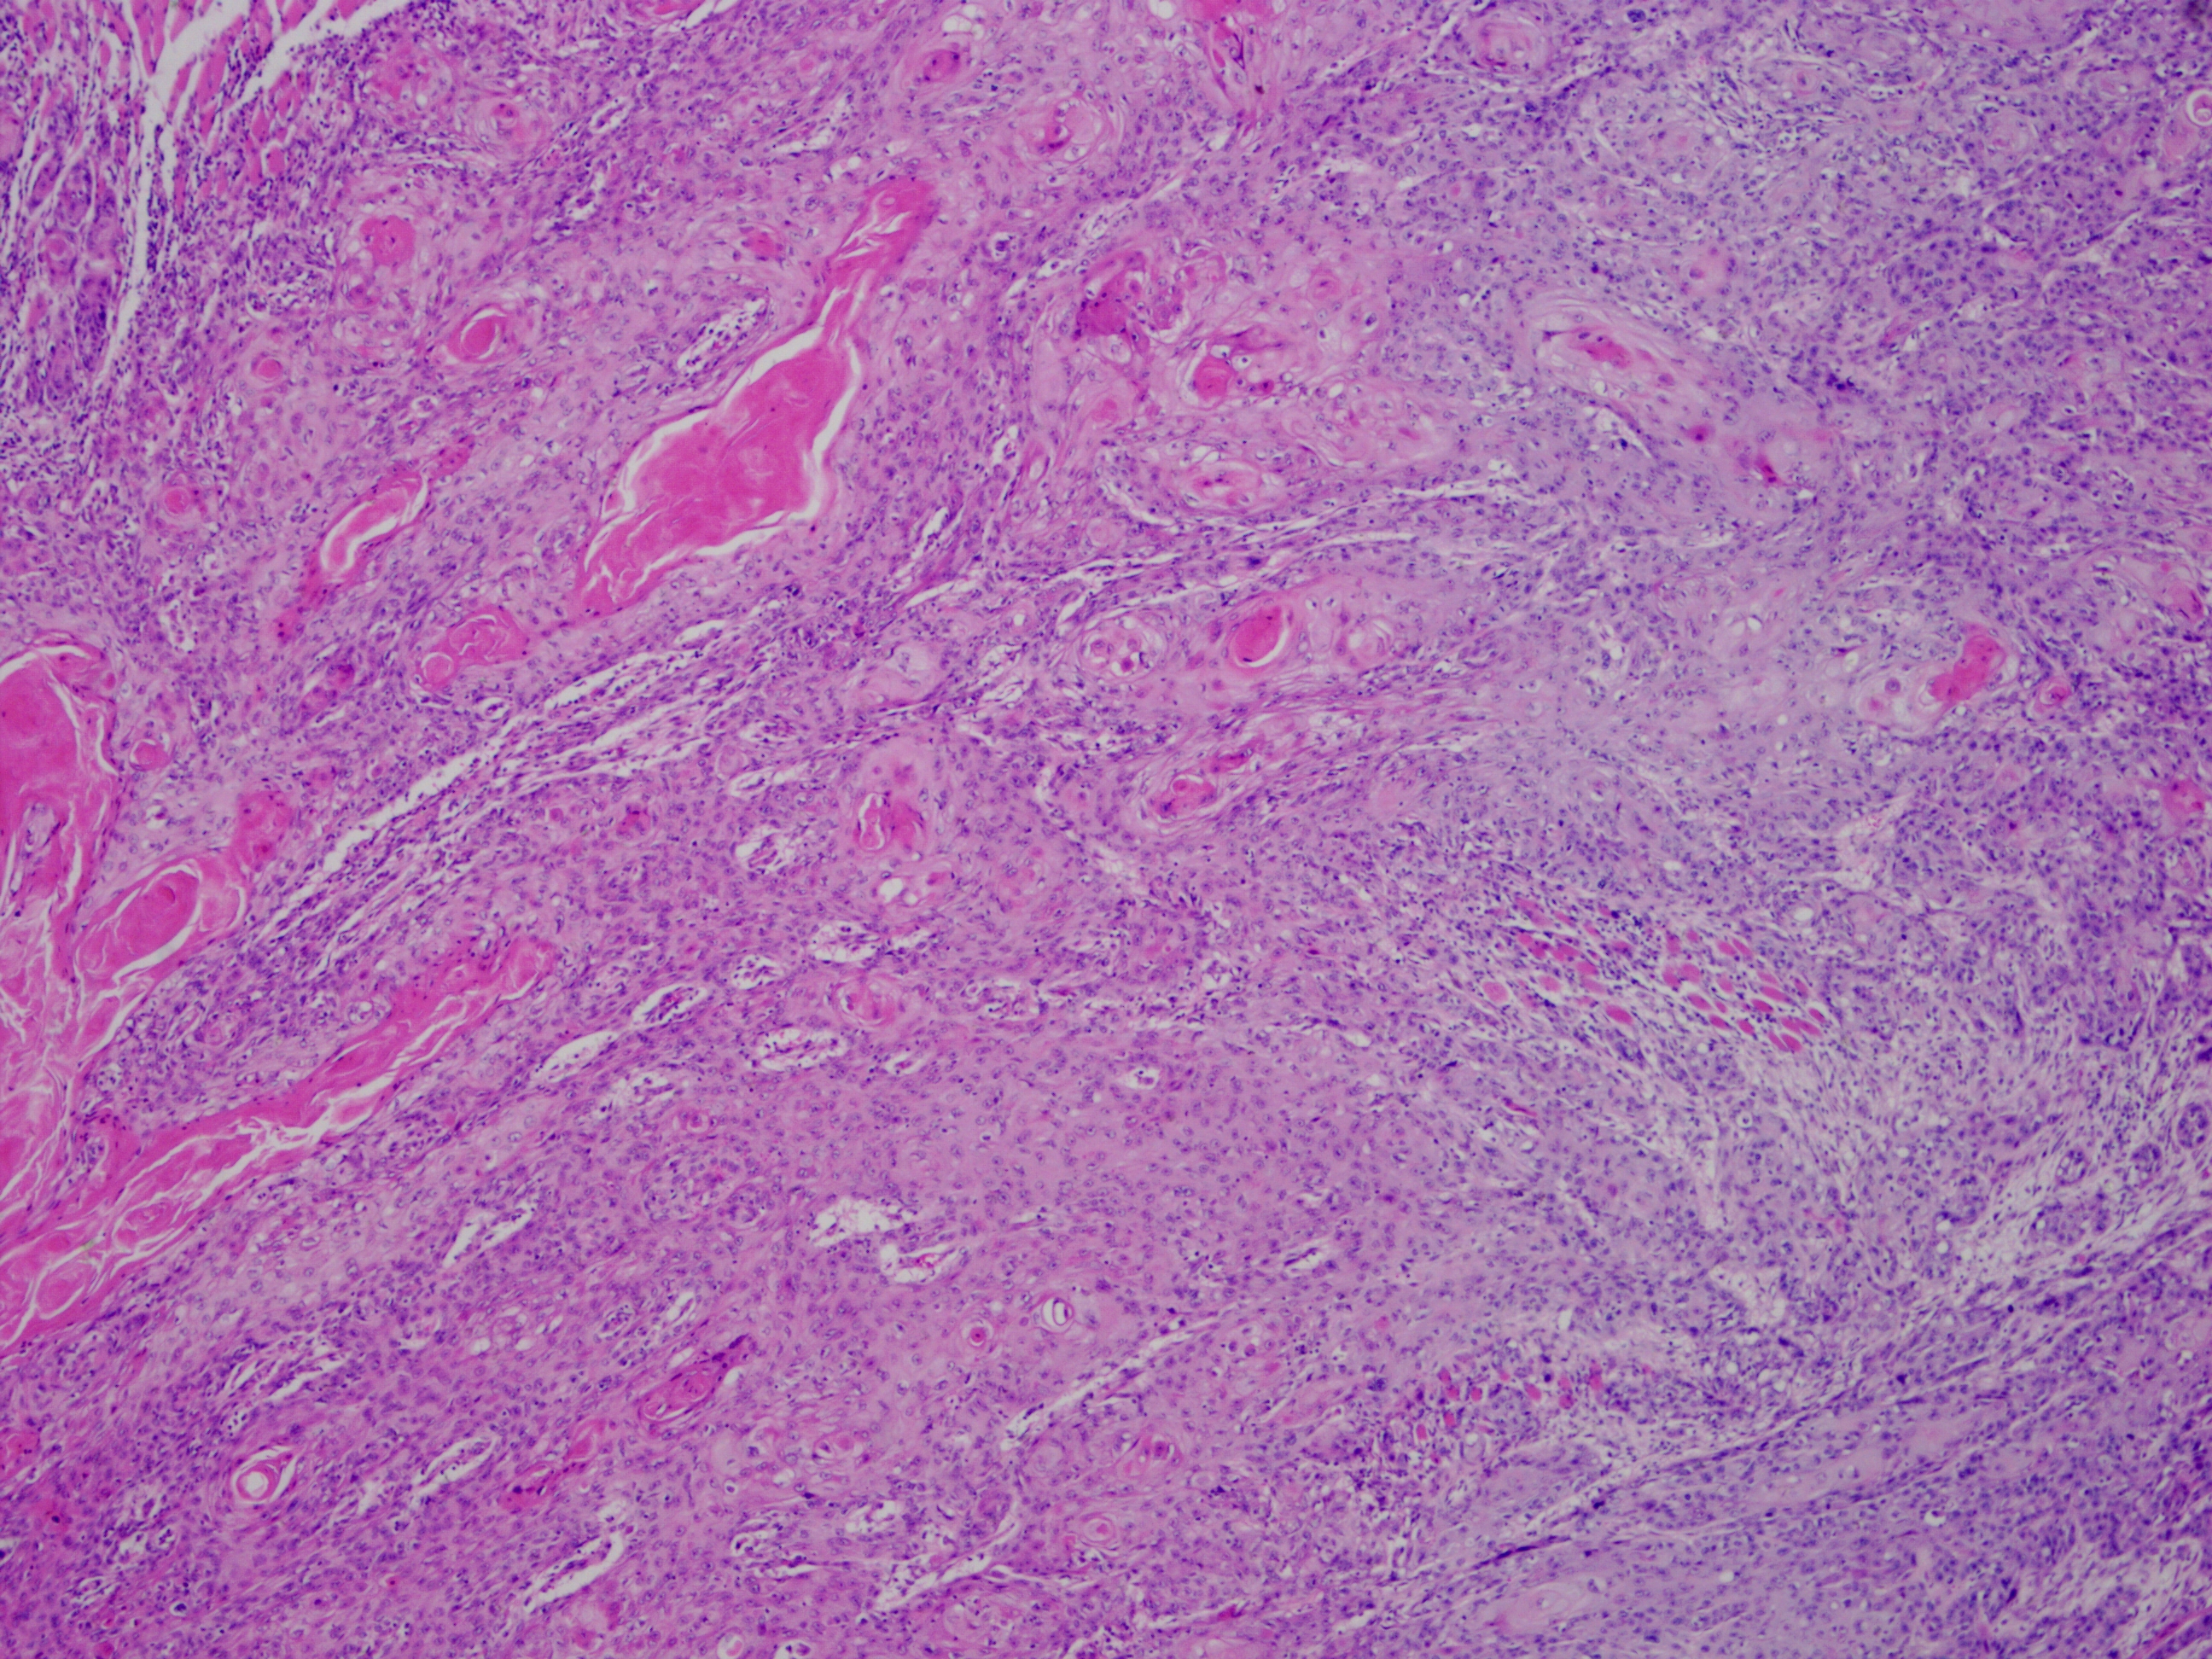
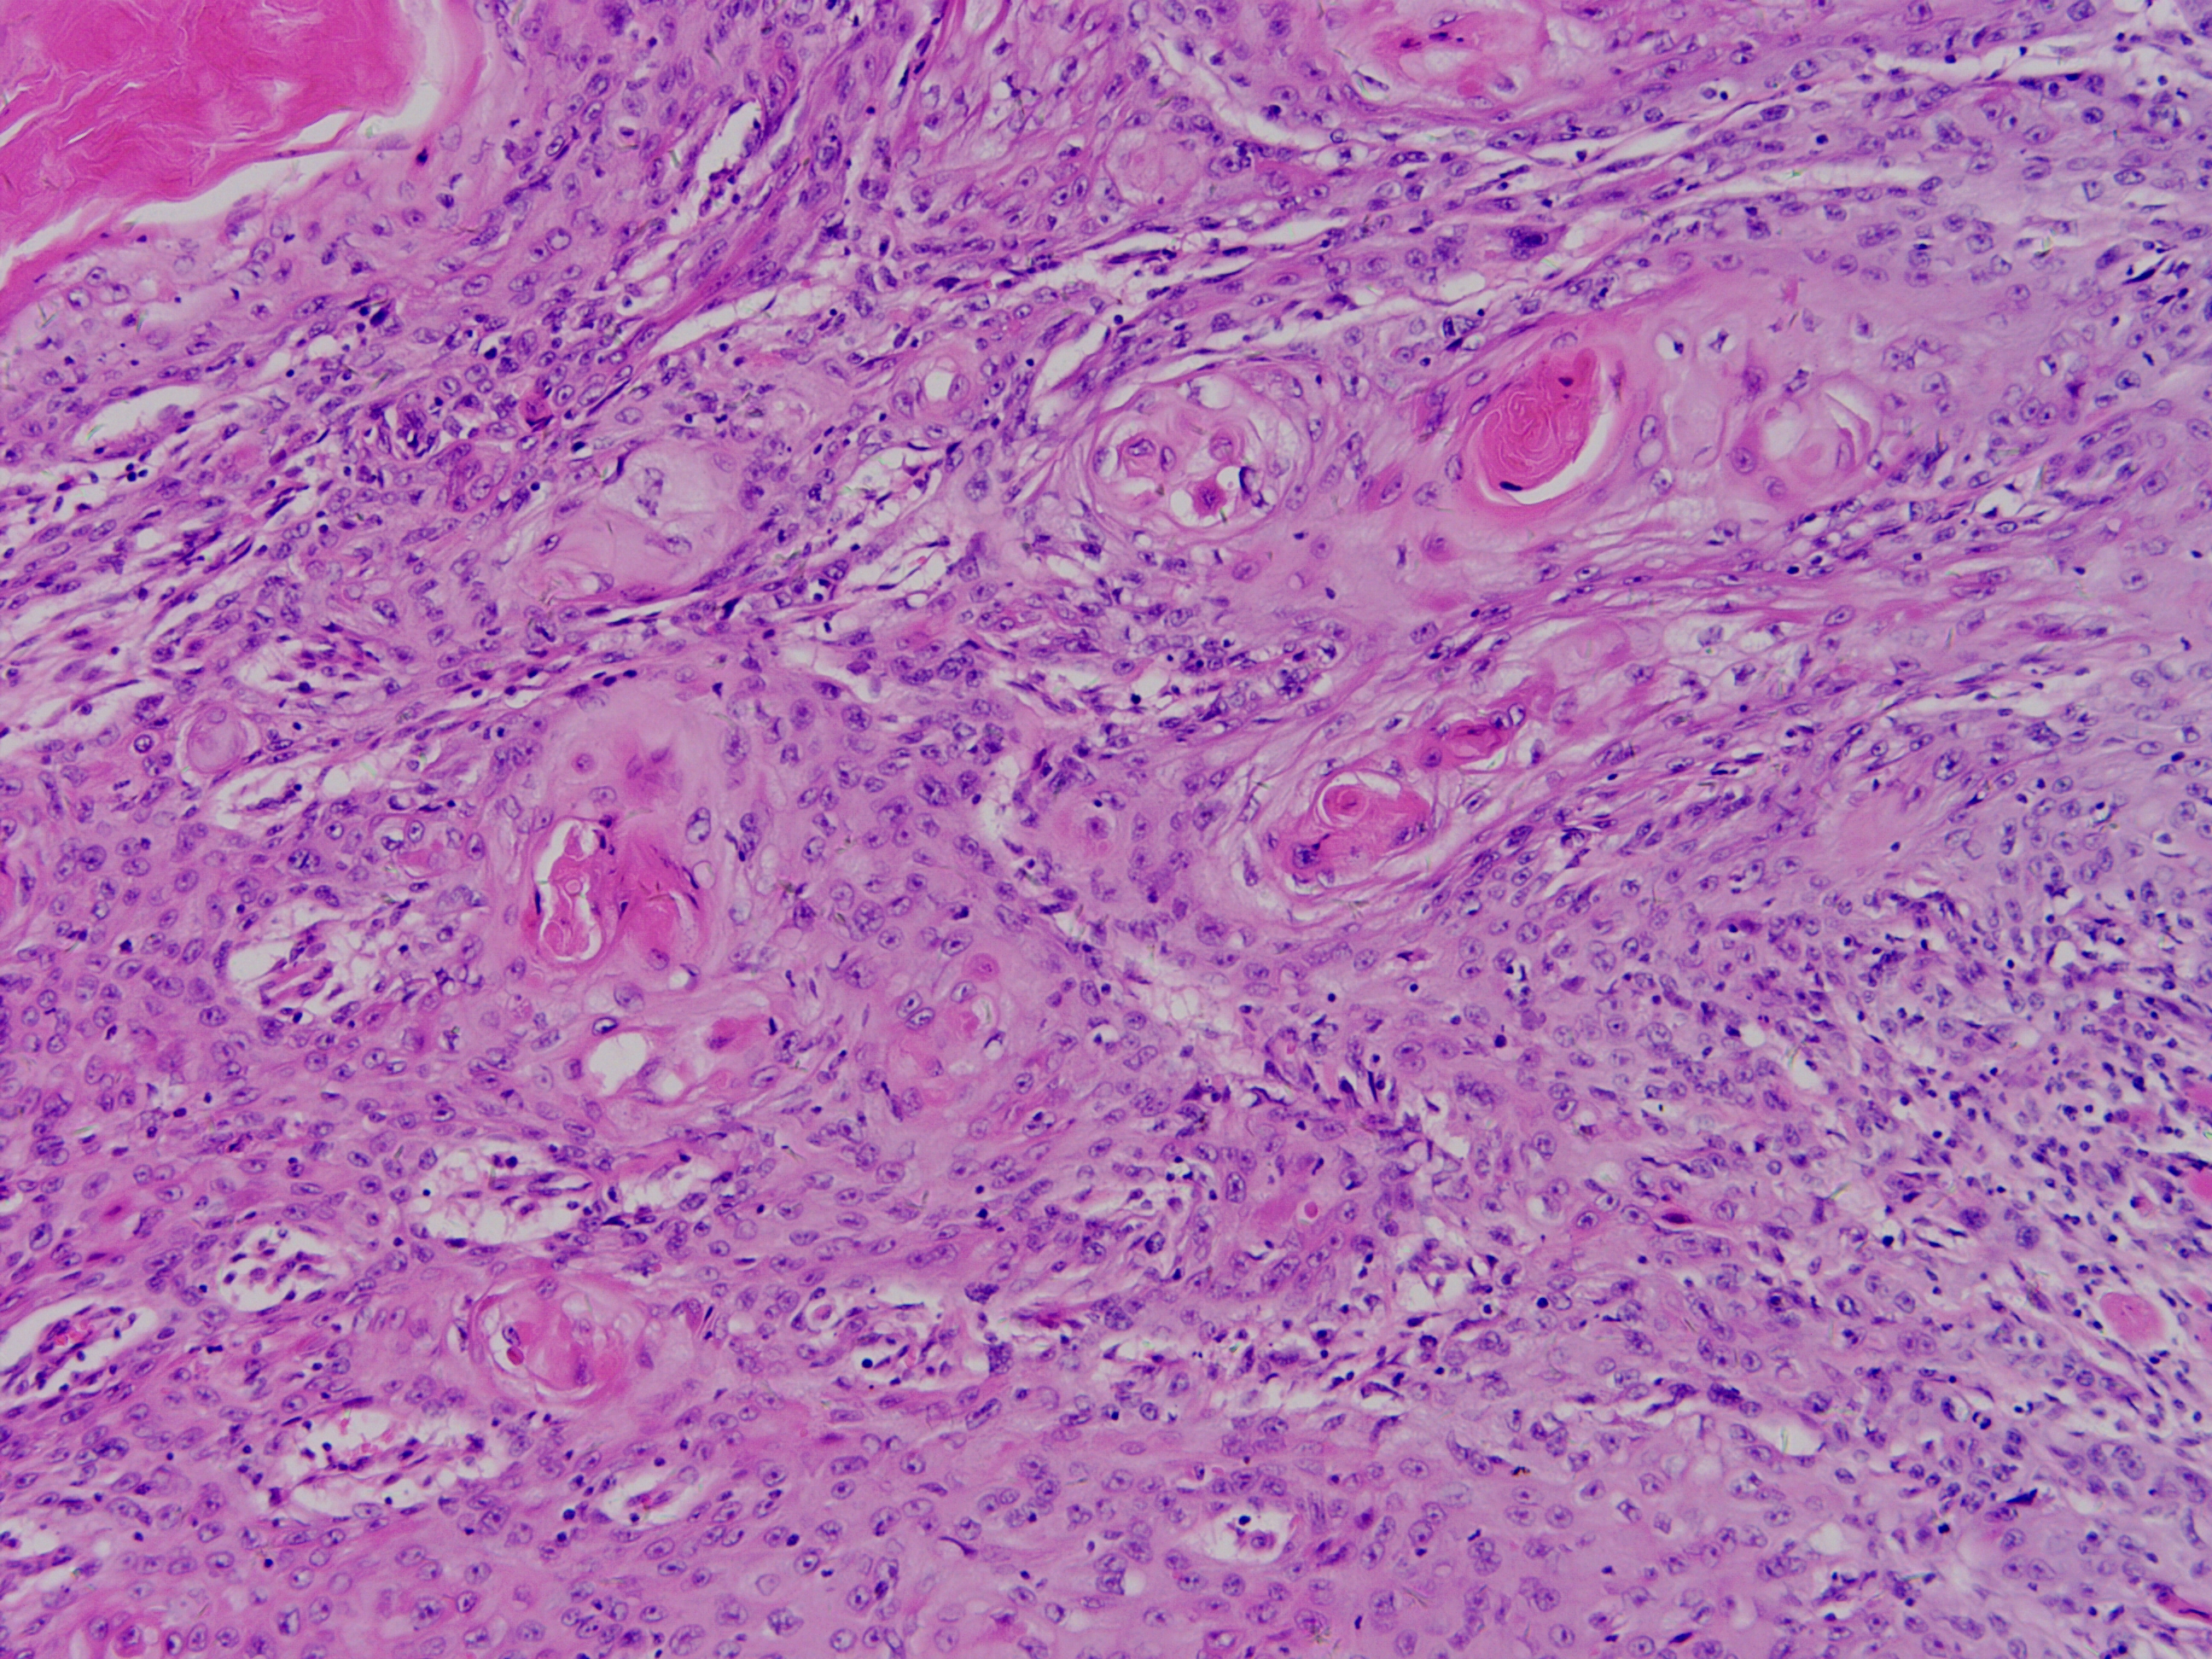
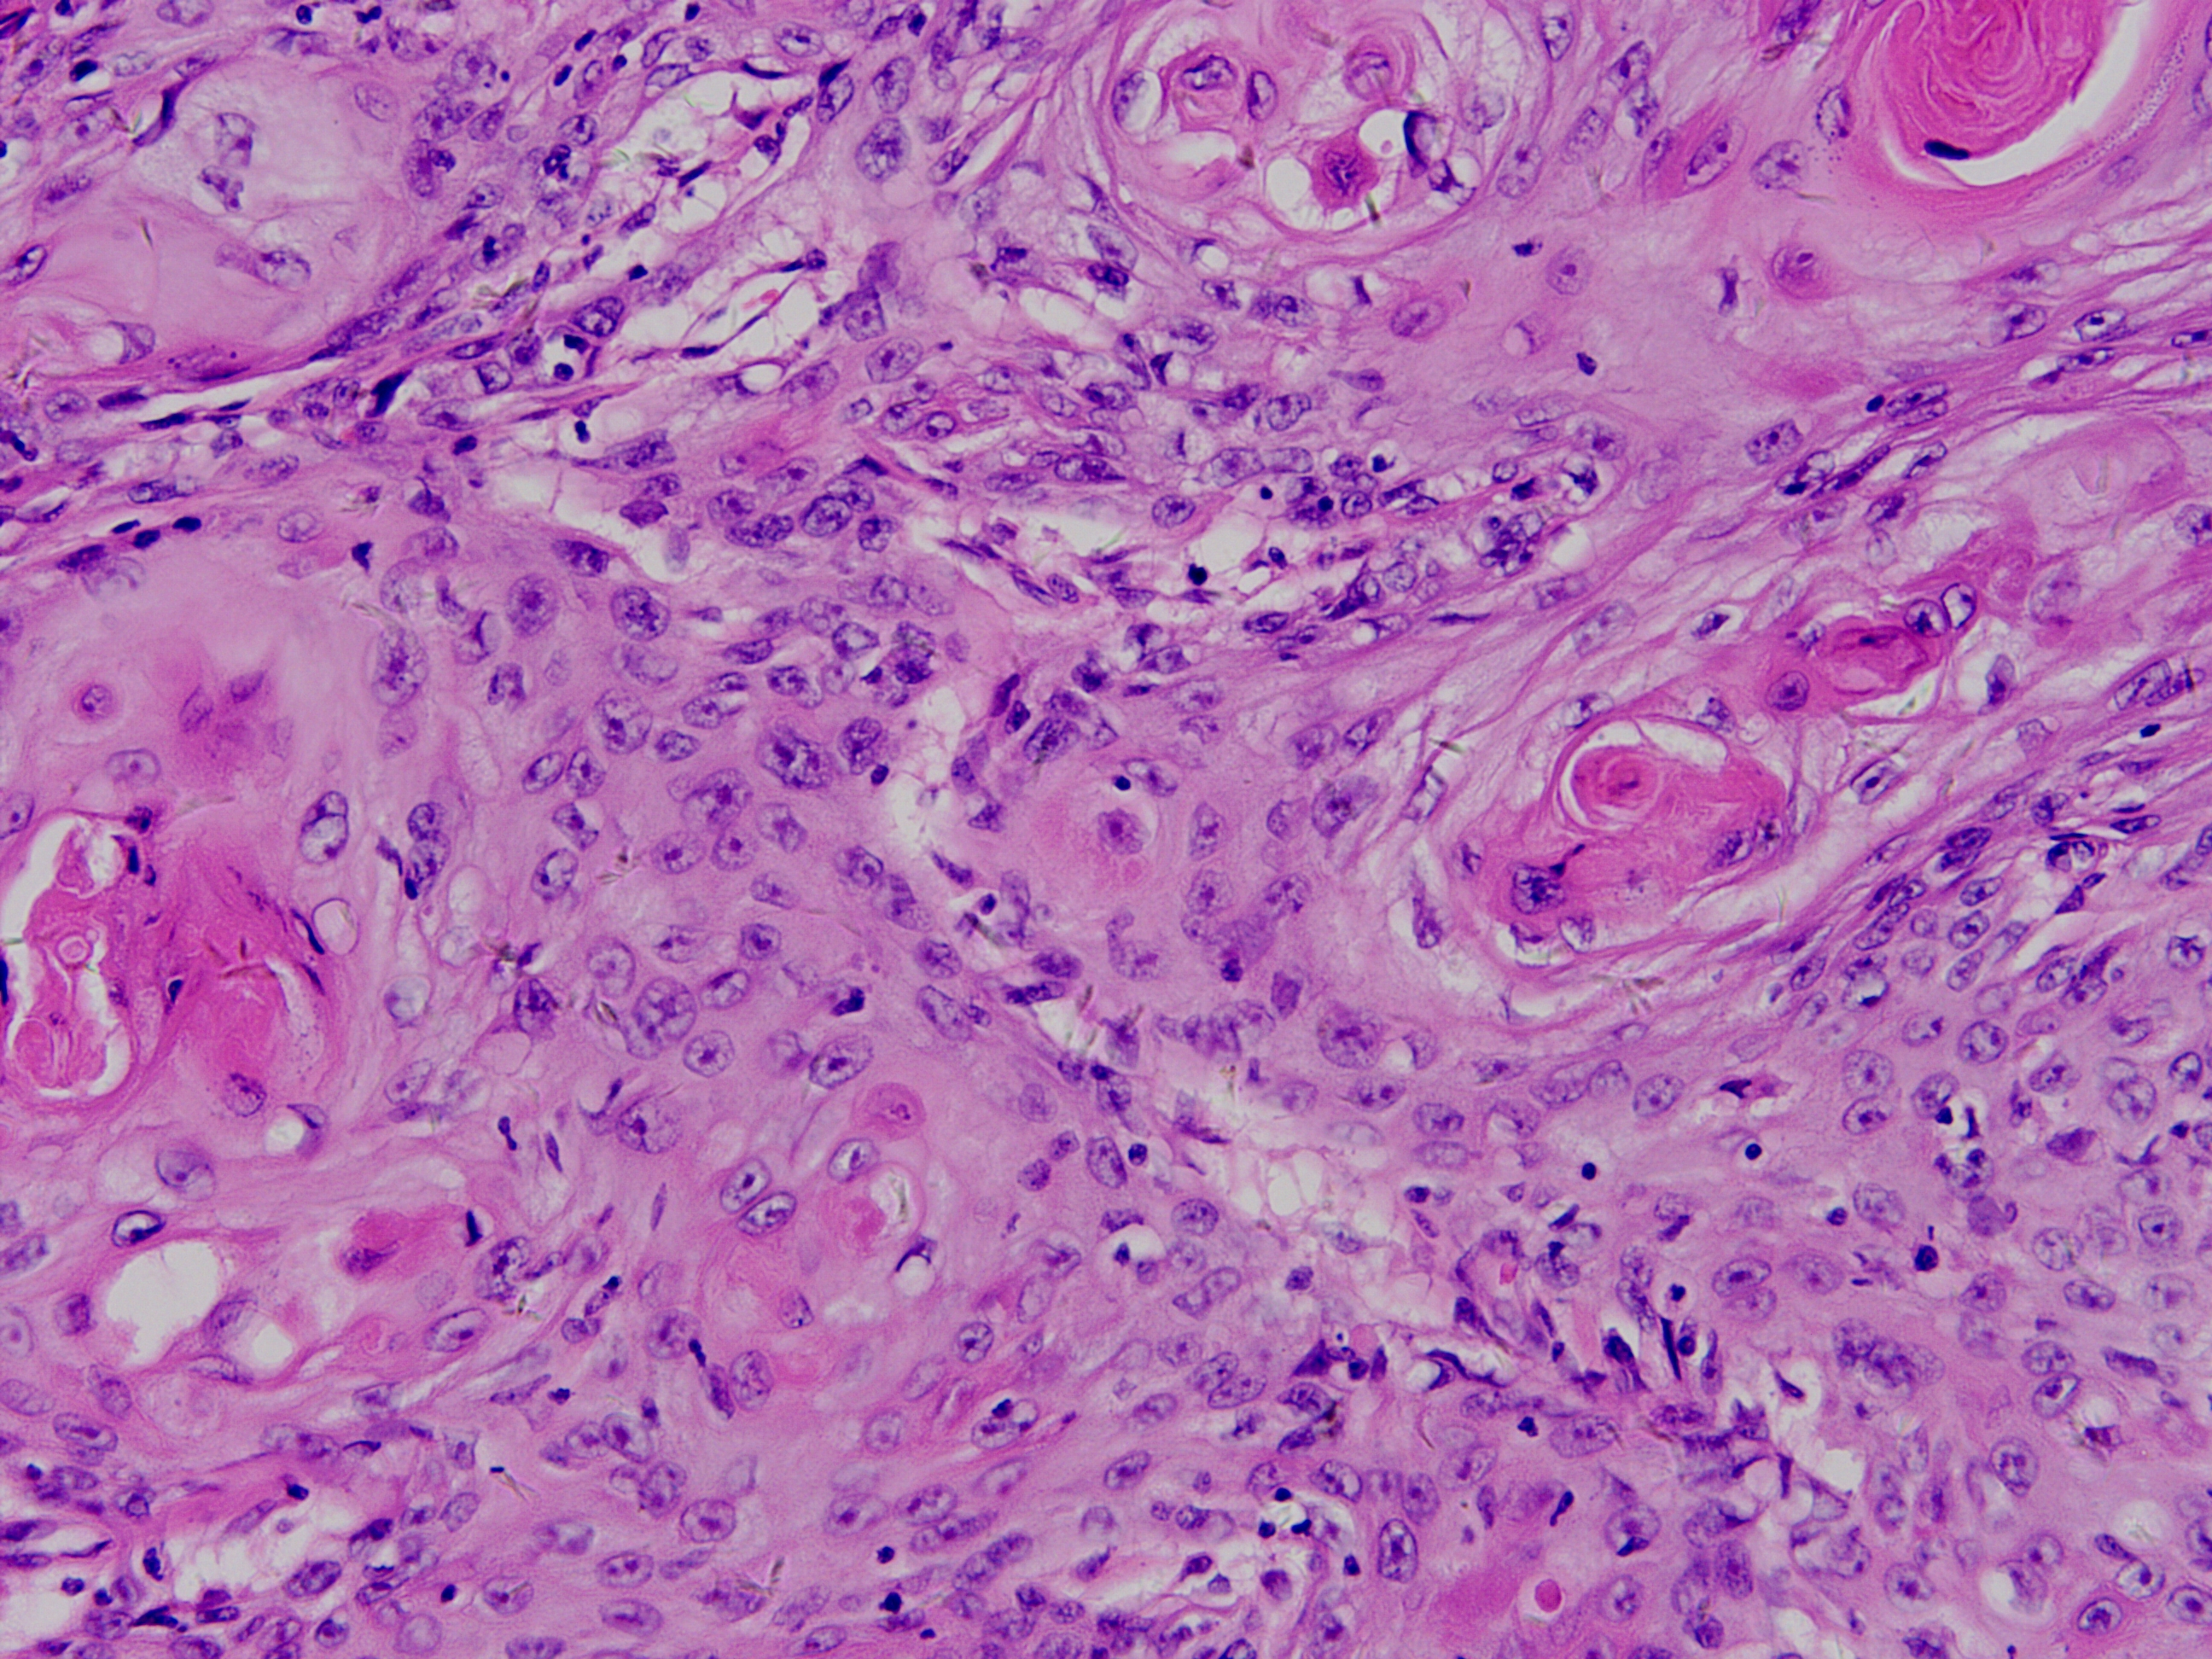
Light microscopy, hematoxylin and eosin stain, tissue from the tongue. In view is the center of the lesion at original magnifications of x40, x100 and x200, in that order.
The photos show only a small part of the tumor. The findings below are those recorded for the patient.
The diagnosis is moderately differentiated squamous cell carcinoma of the tongue. Recorded findings include vascular invasion and lymph node metastasis. The record shows no perineural invasion (PNI). The surgical margin was negative.